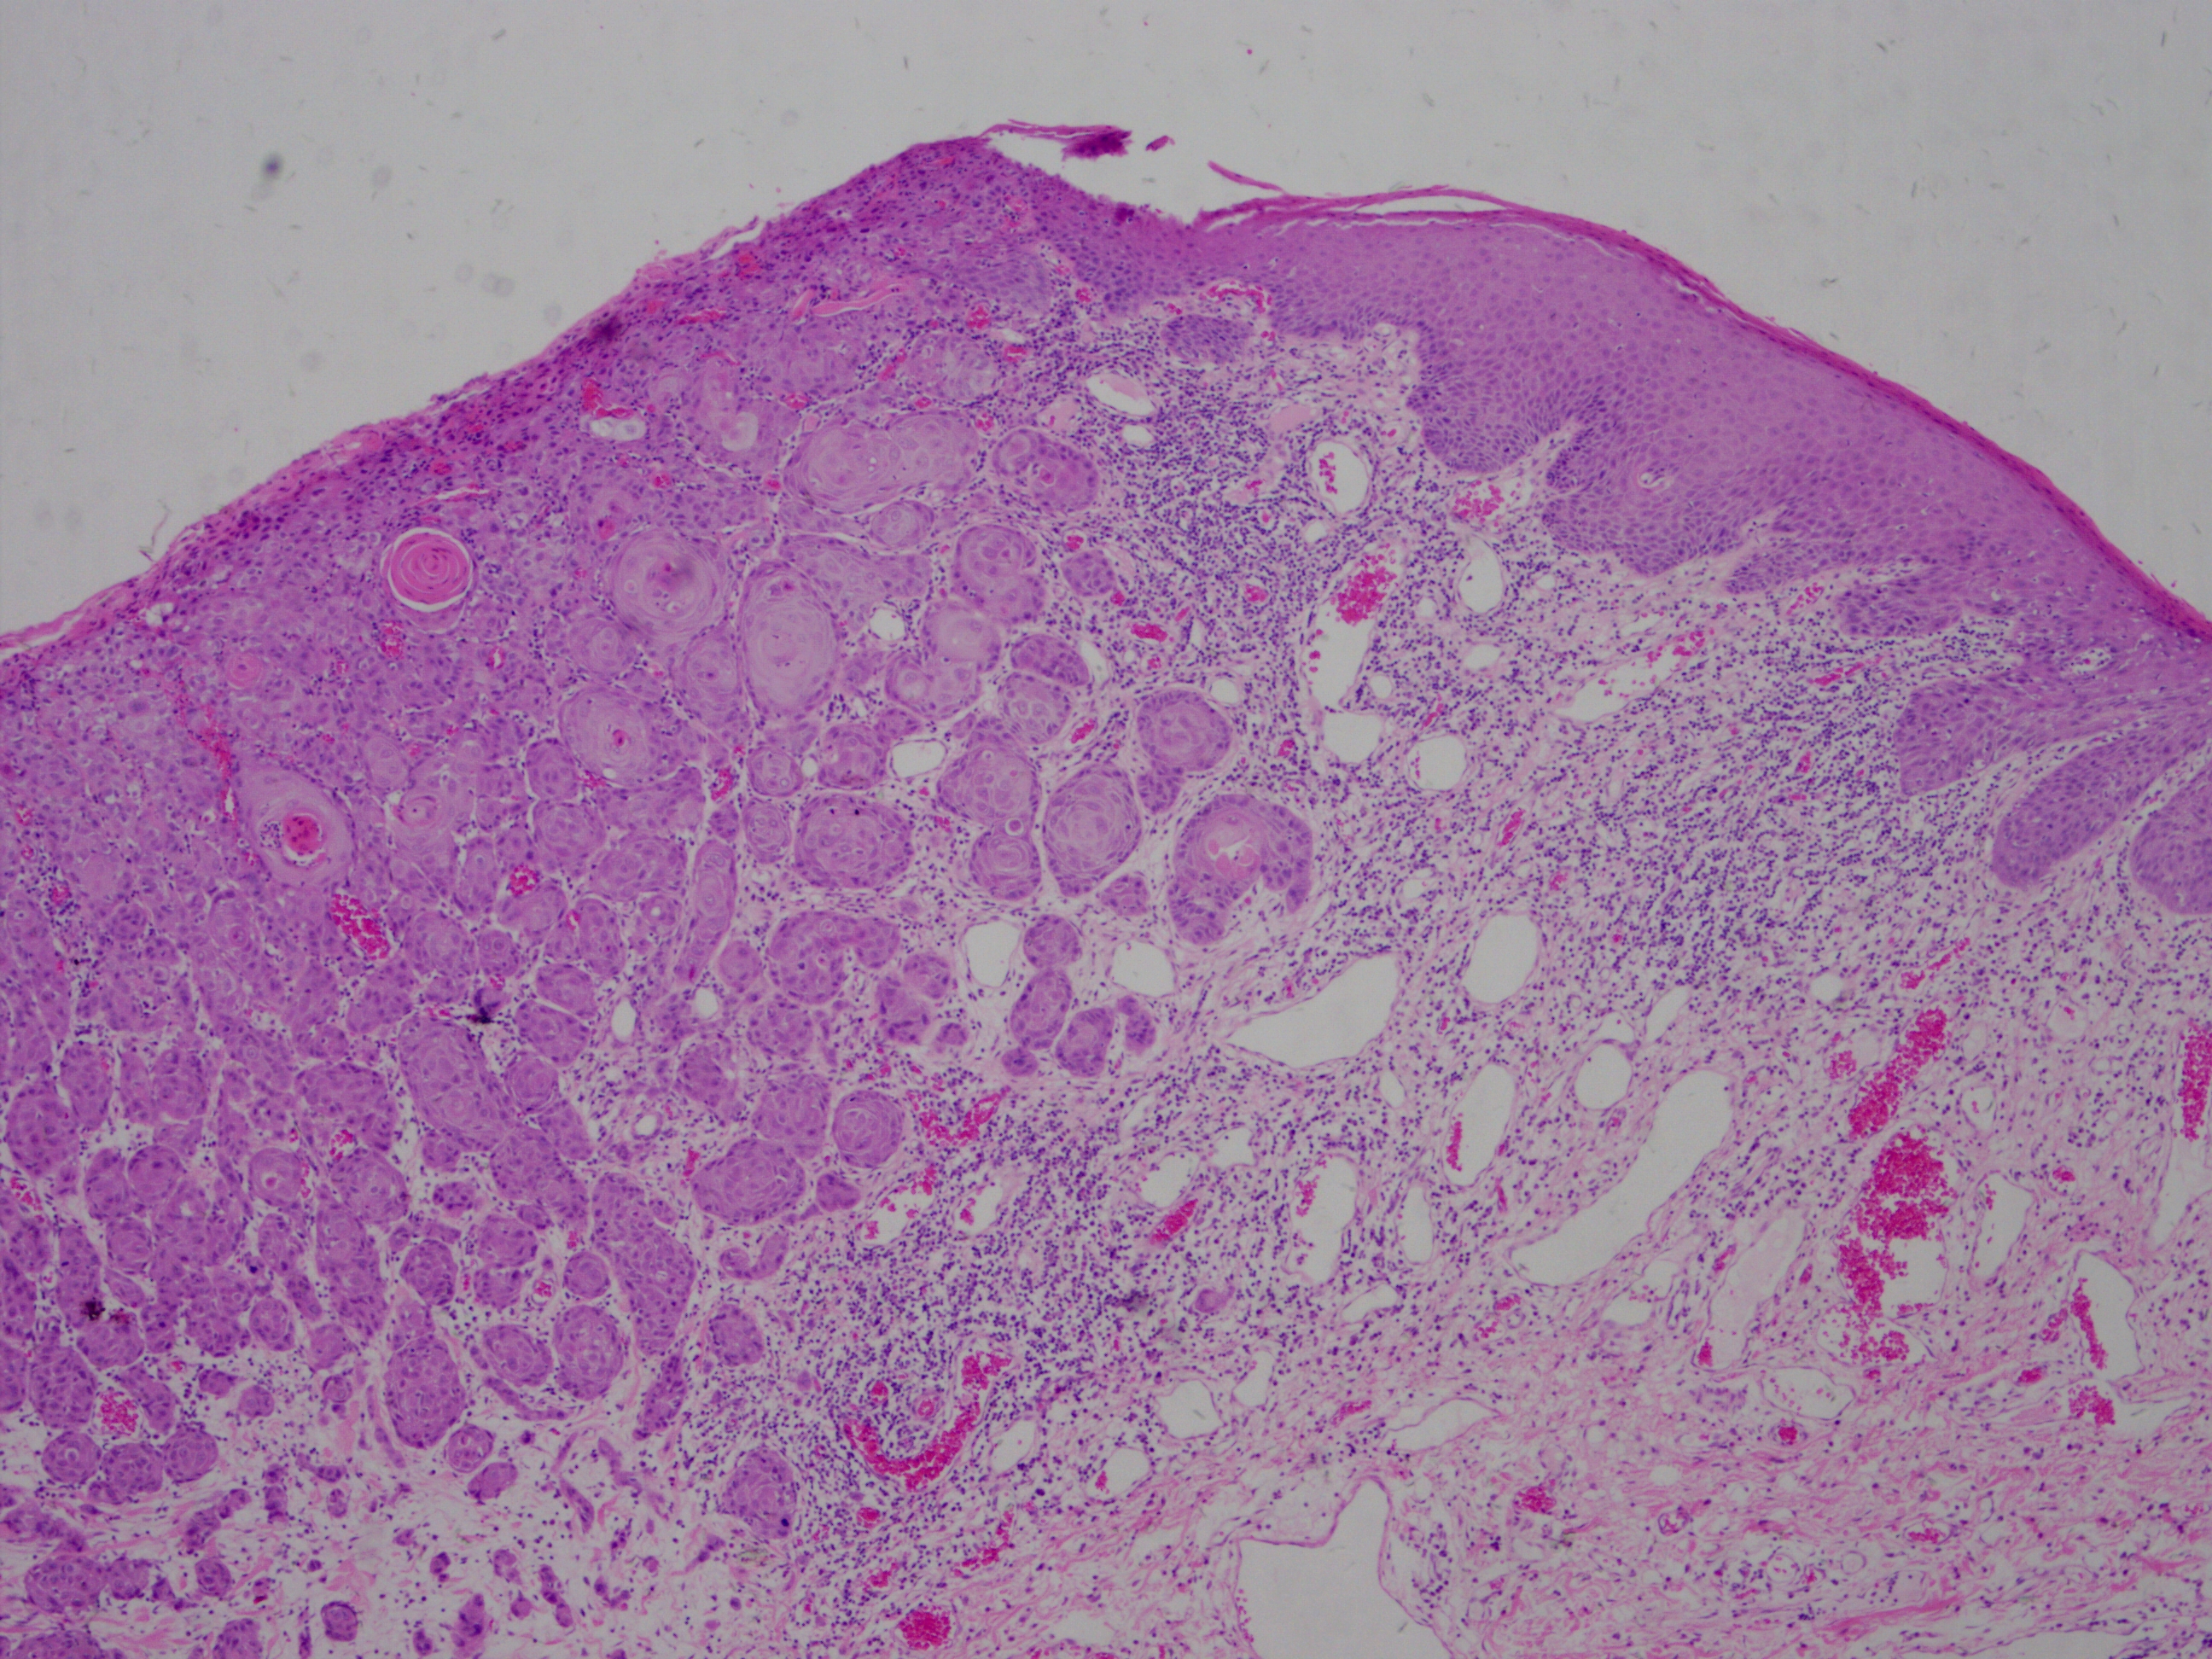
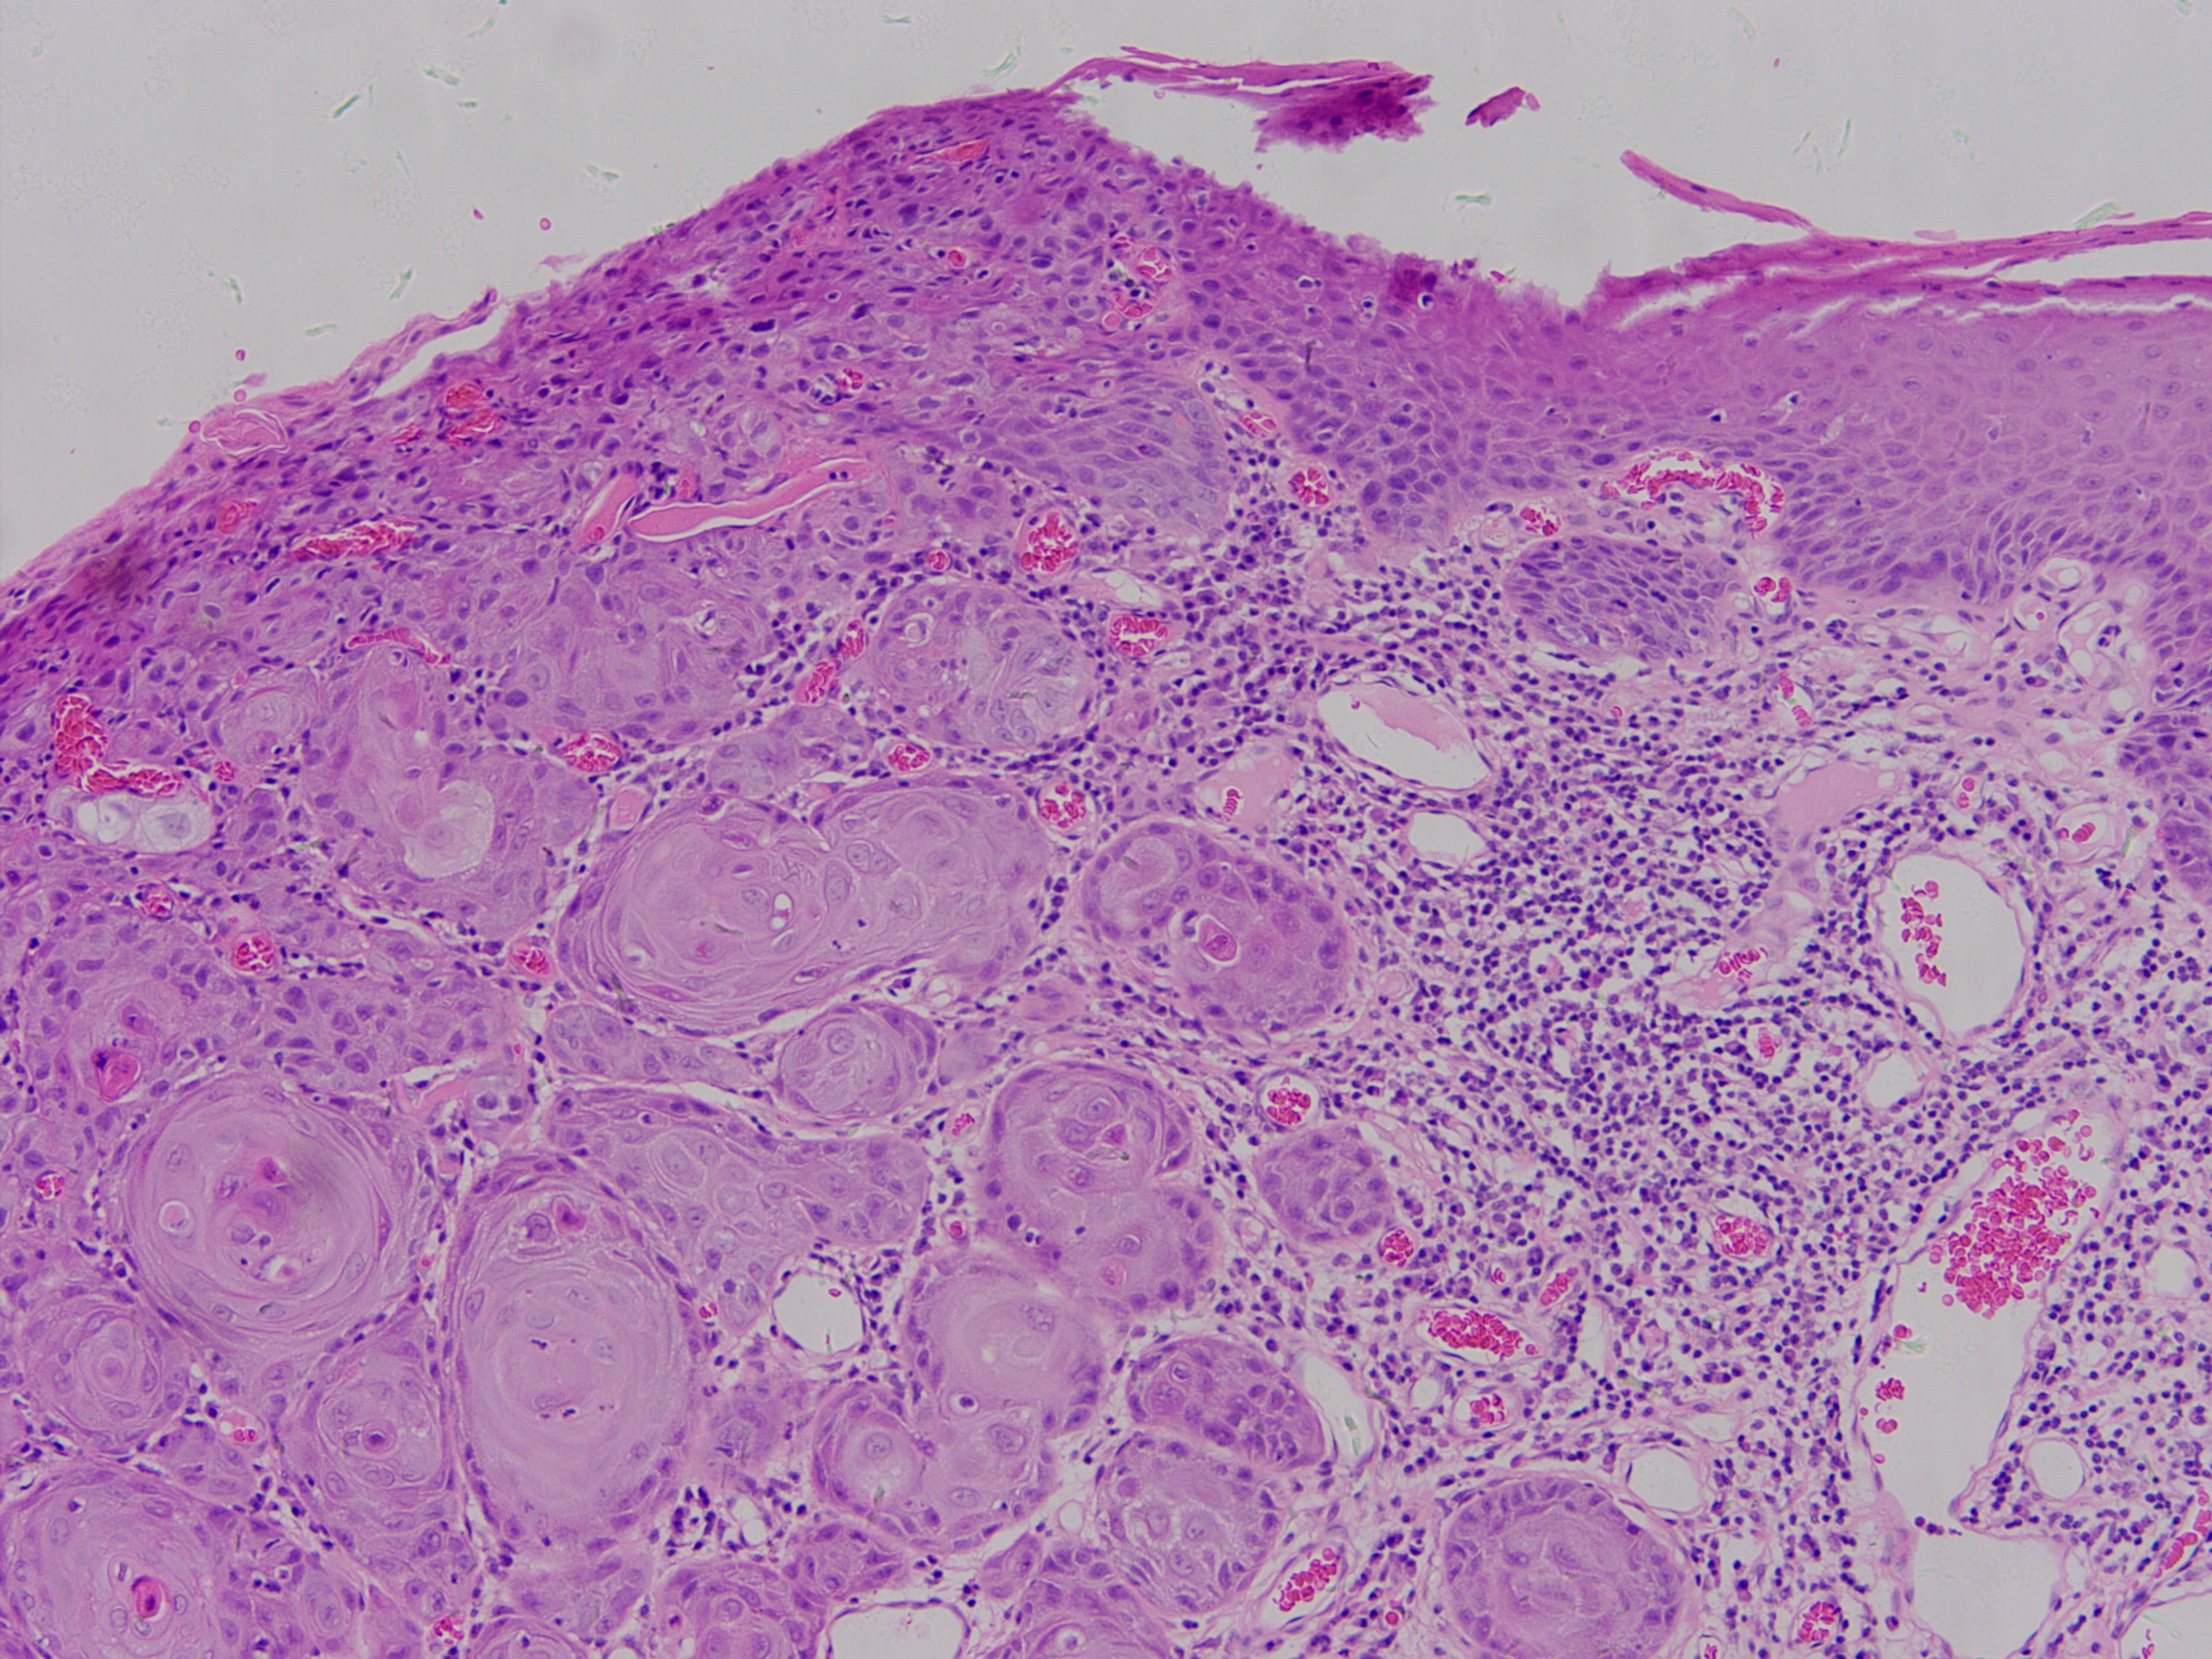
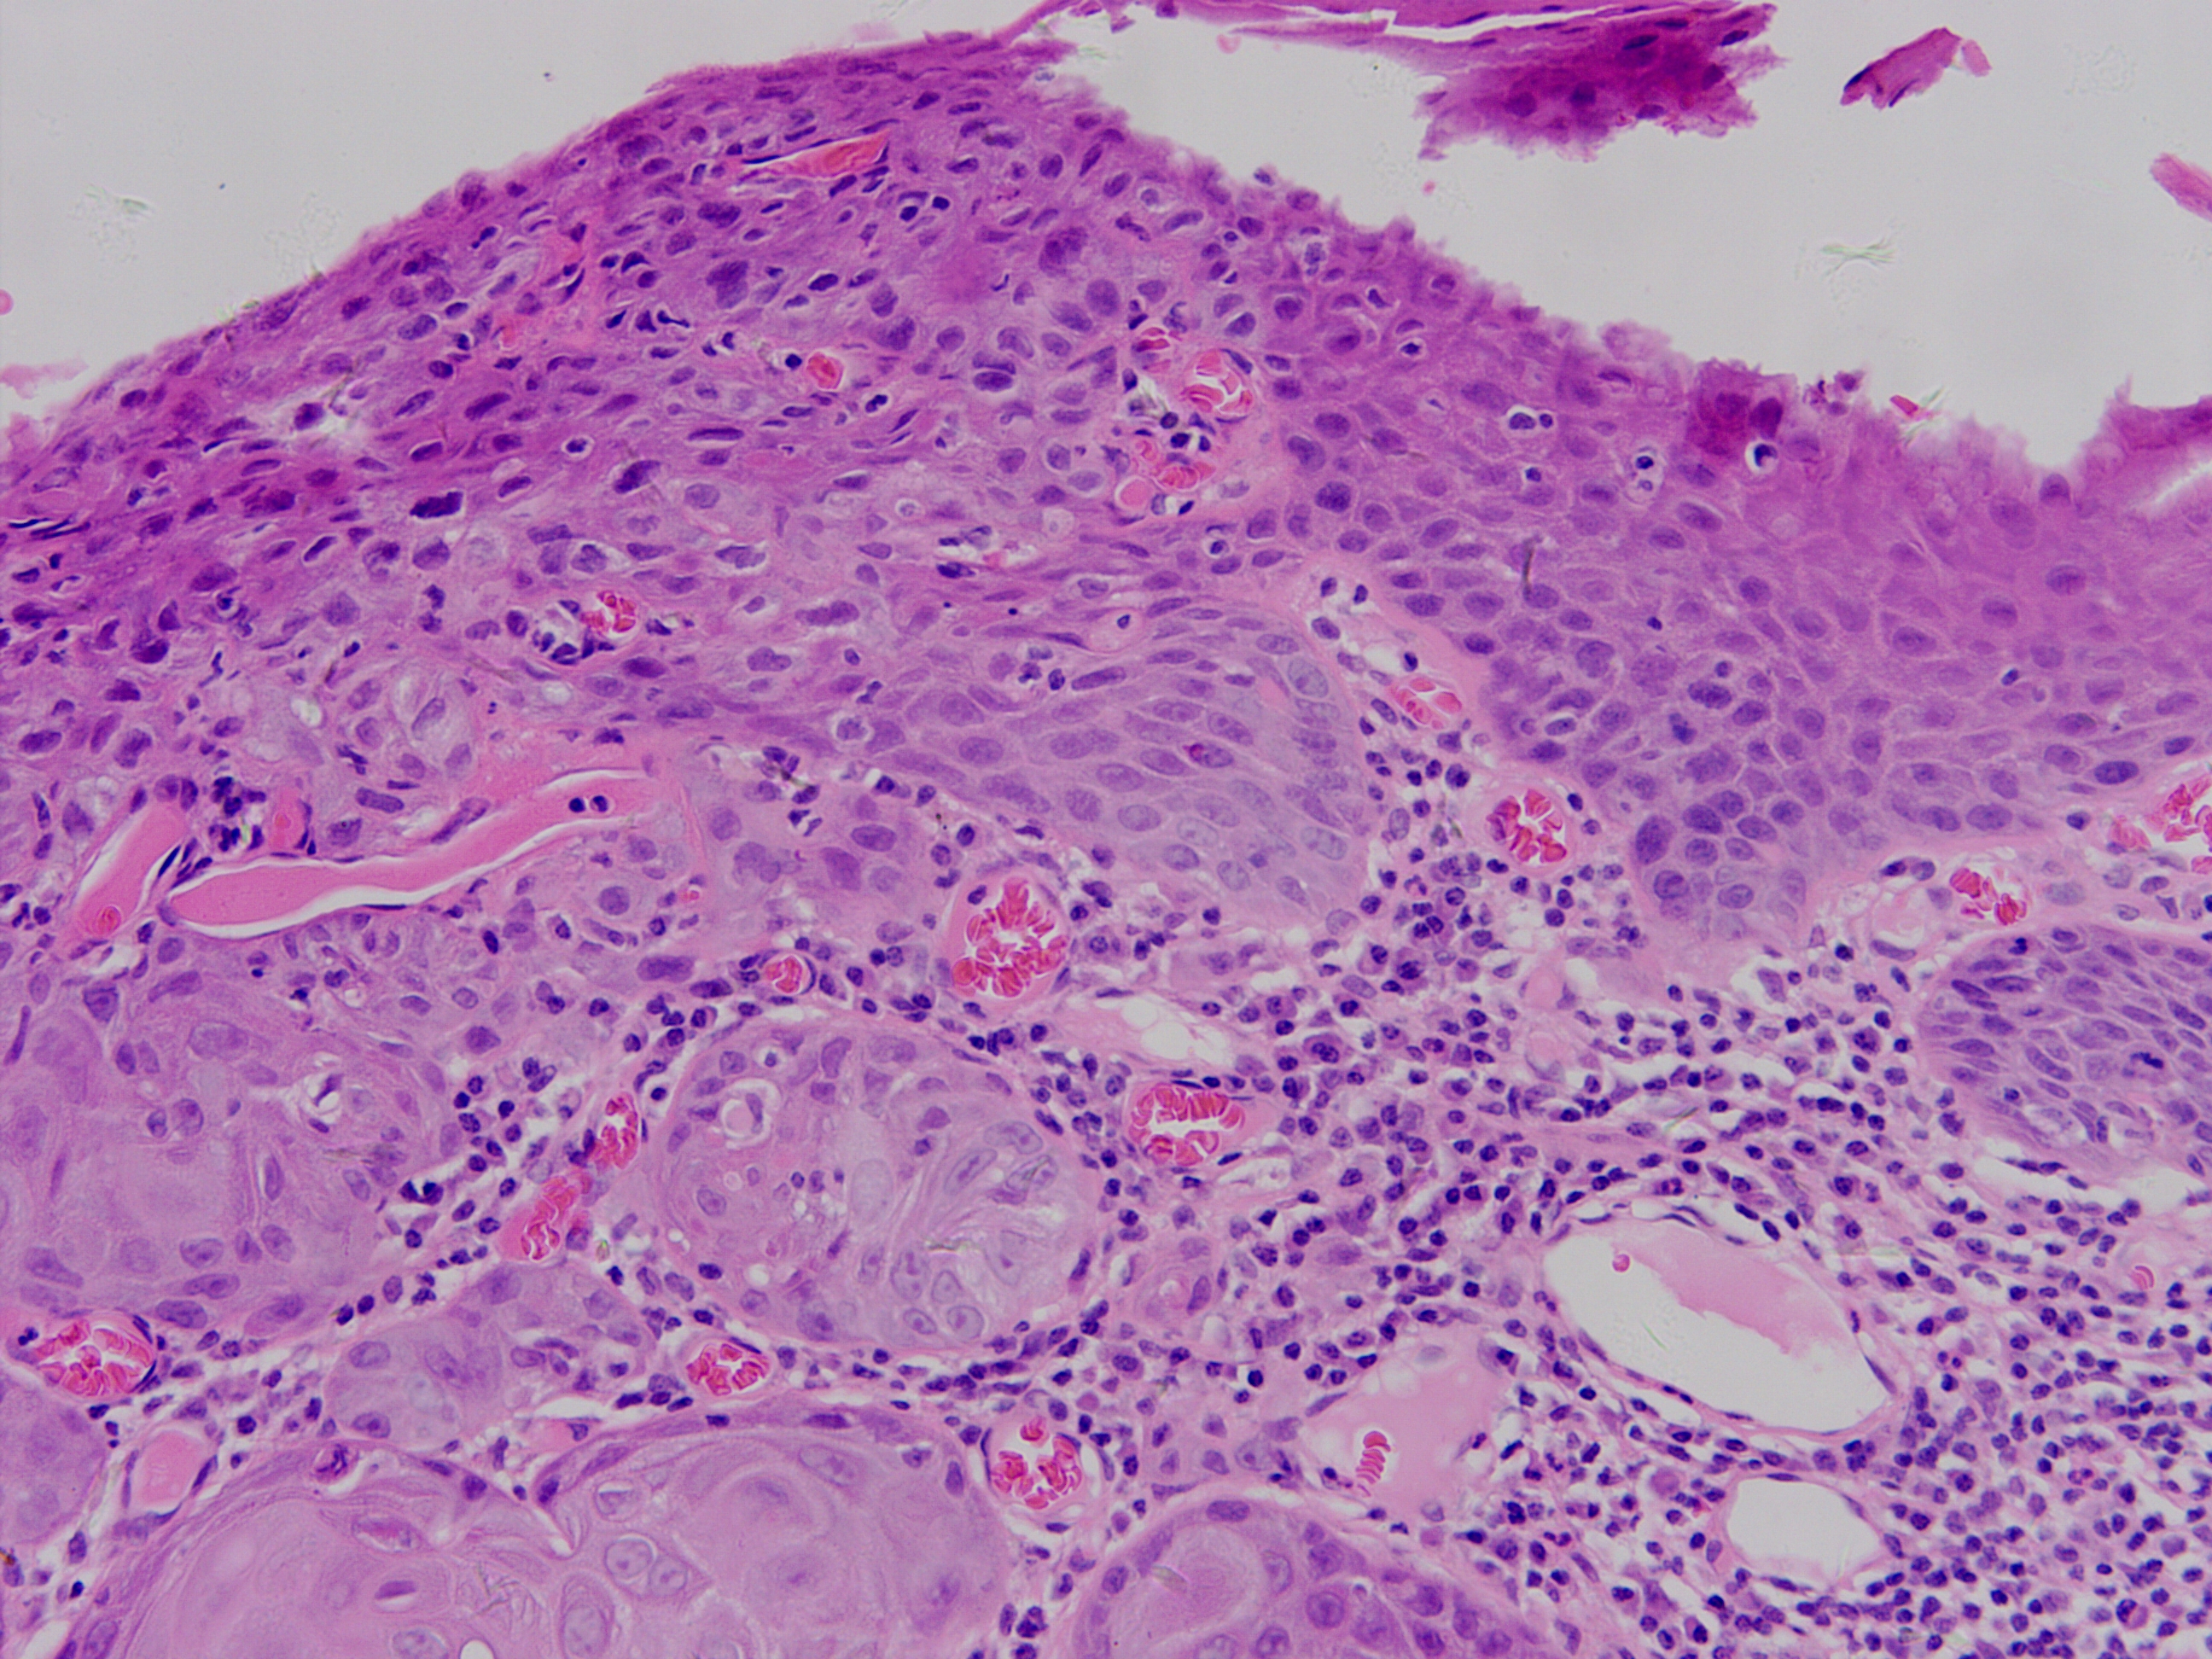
Hematoxylin and eosin section from the buccal mucosa, with the lesion photographed through the microscope using 4x, 10x and 20x objectives, in that order.
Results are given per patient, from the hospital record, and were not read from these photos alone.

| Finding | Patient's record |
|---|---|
| Diagnosis | squamous cell carcinoma |
| Histologic grade | moderately differentiated |
| Intravascular tumor emboli | none recorded |
| Perineural invasion (PNI) | none recorded |
| Metastasis to head and neck lymph nodes | yes |
| Surgical margin | positive |